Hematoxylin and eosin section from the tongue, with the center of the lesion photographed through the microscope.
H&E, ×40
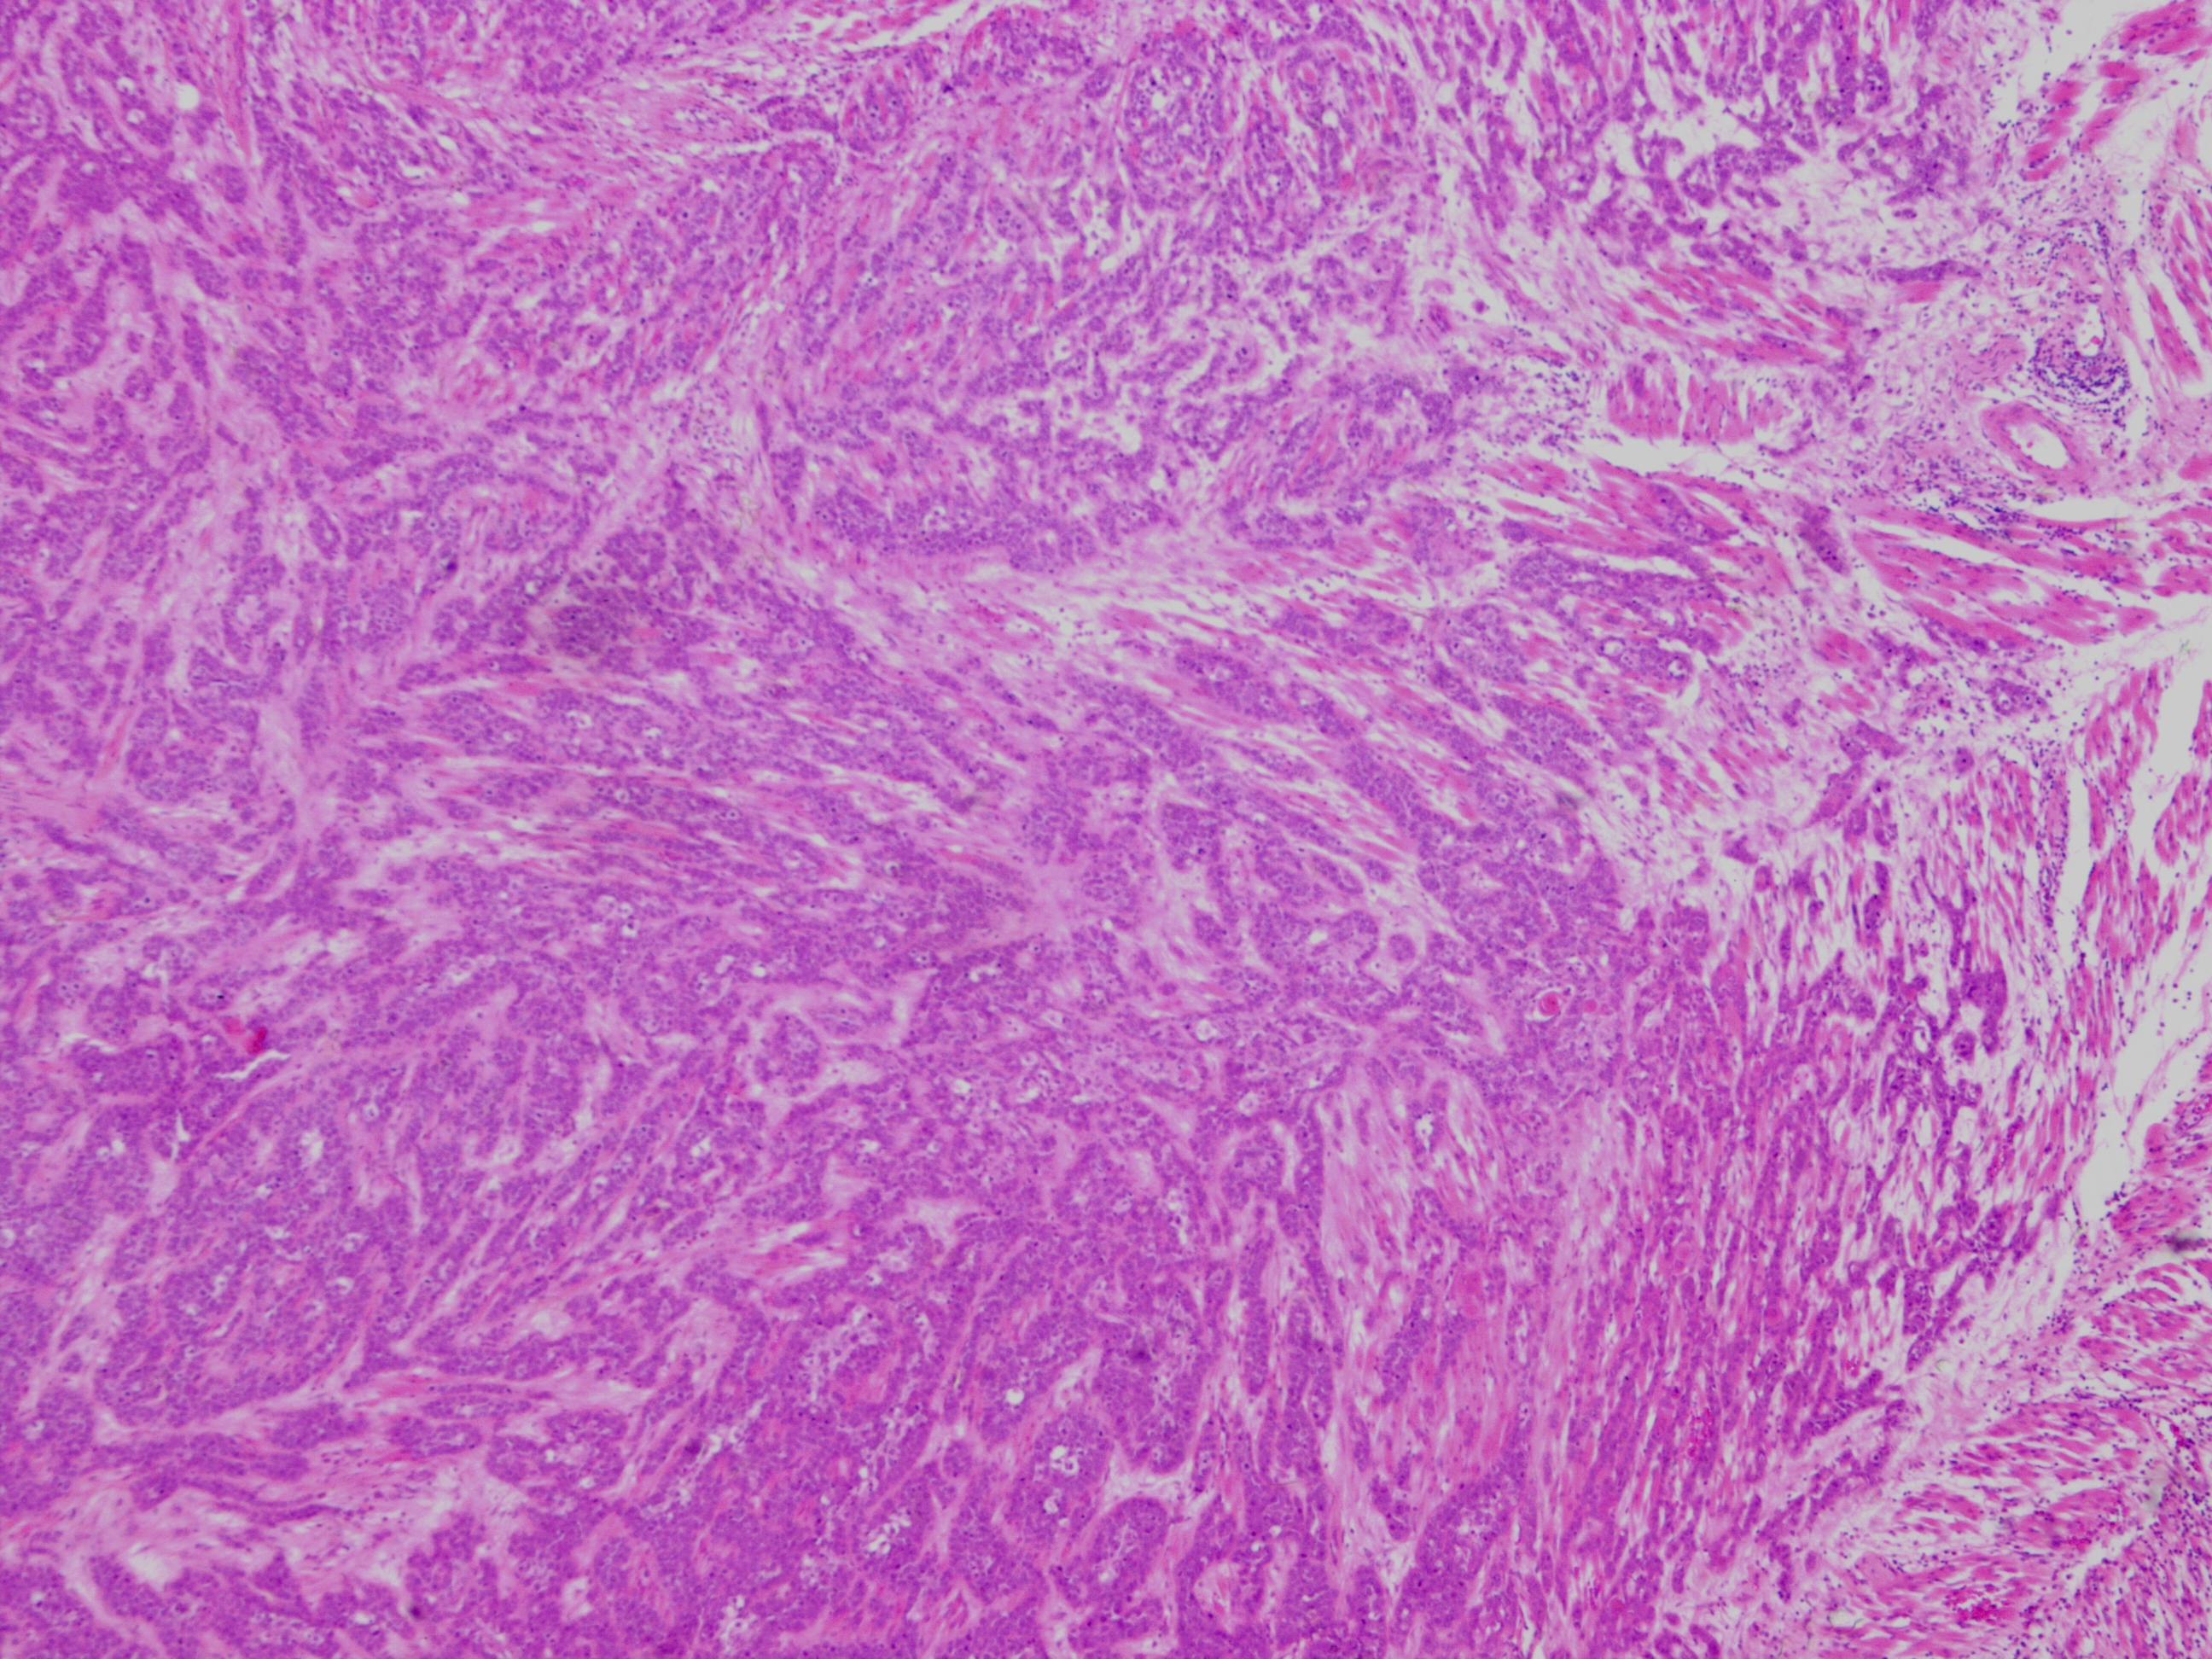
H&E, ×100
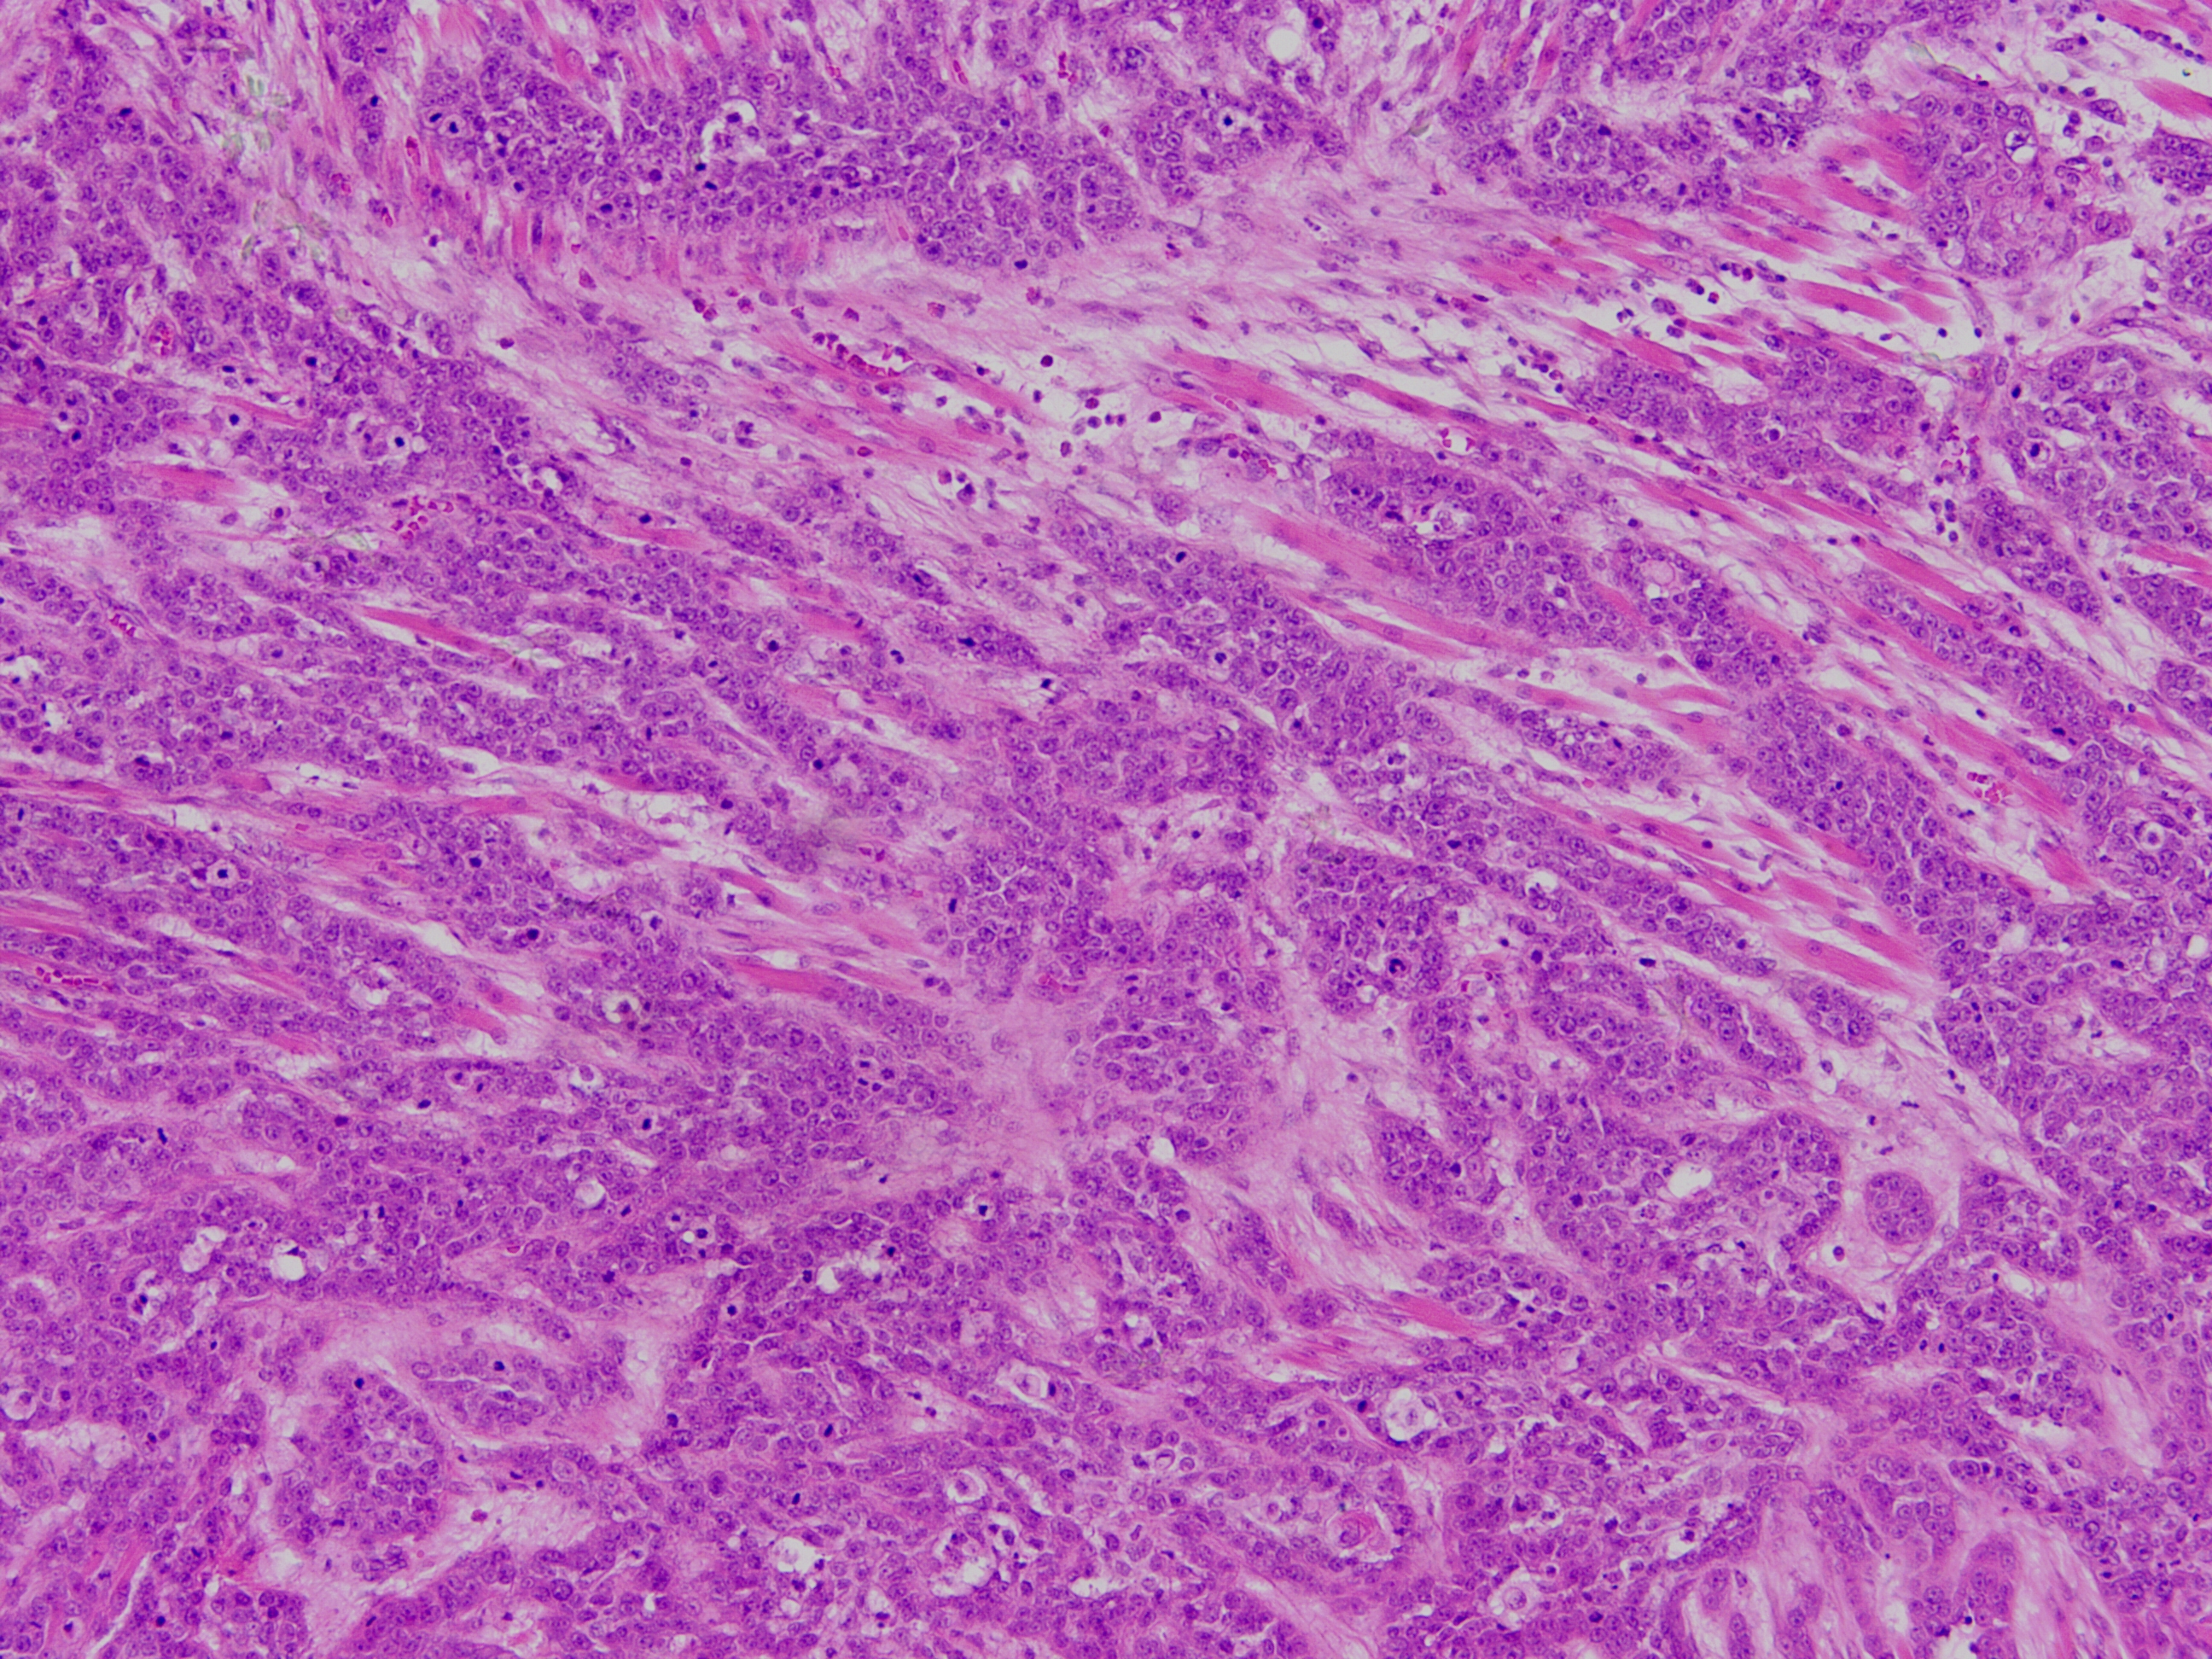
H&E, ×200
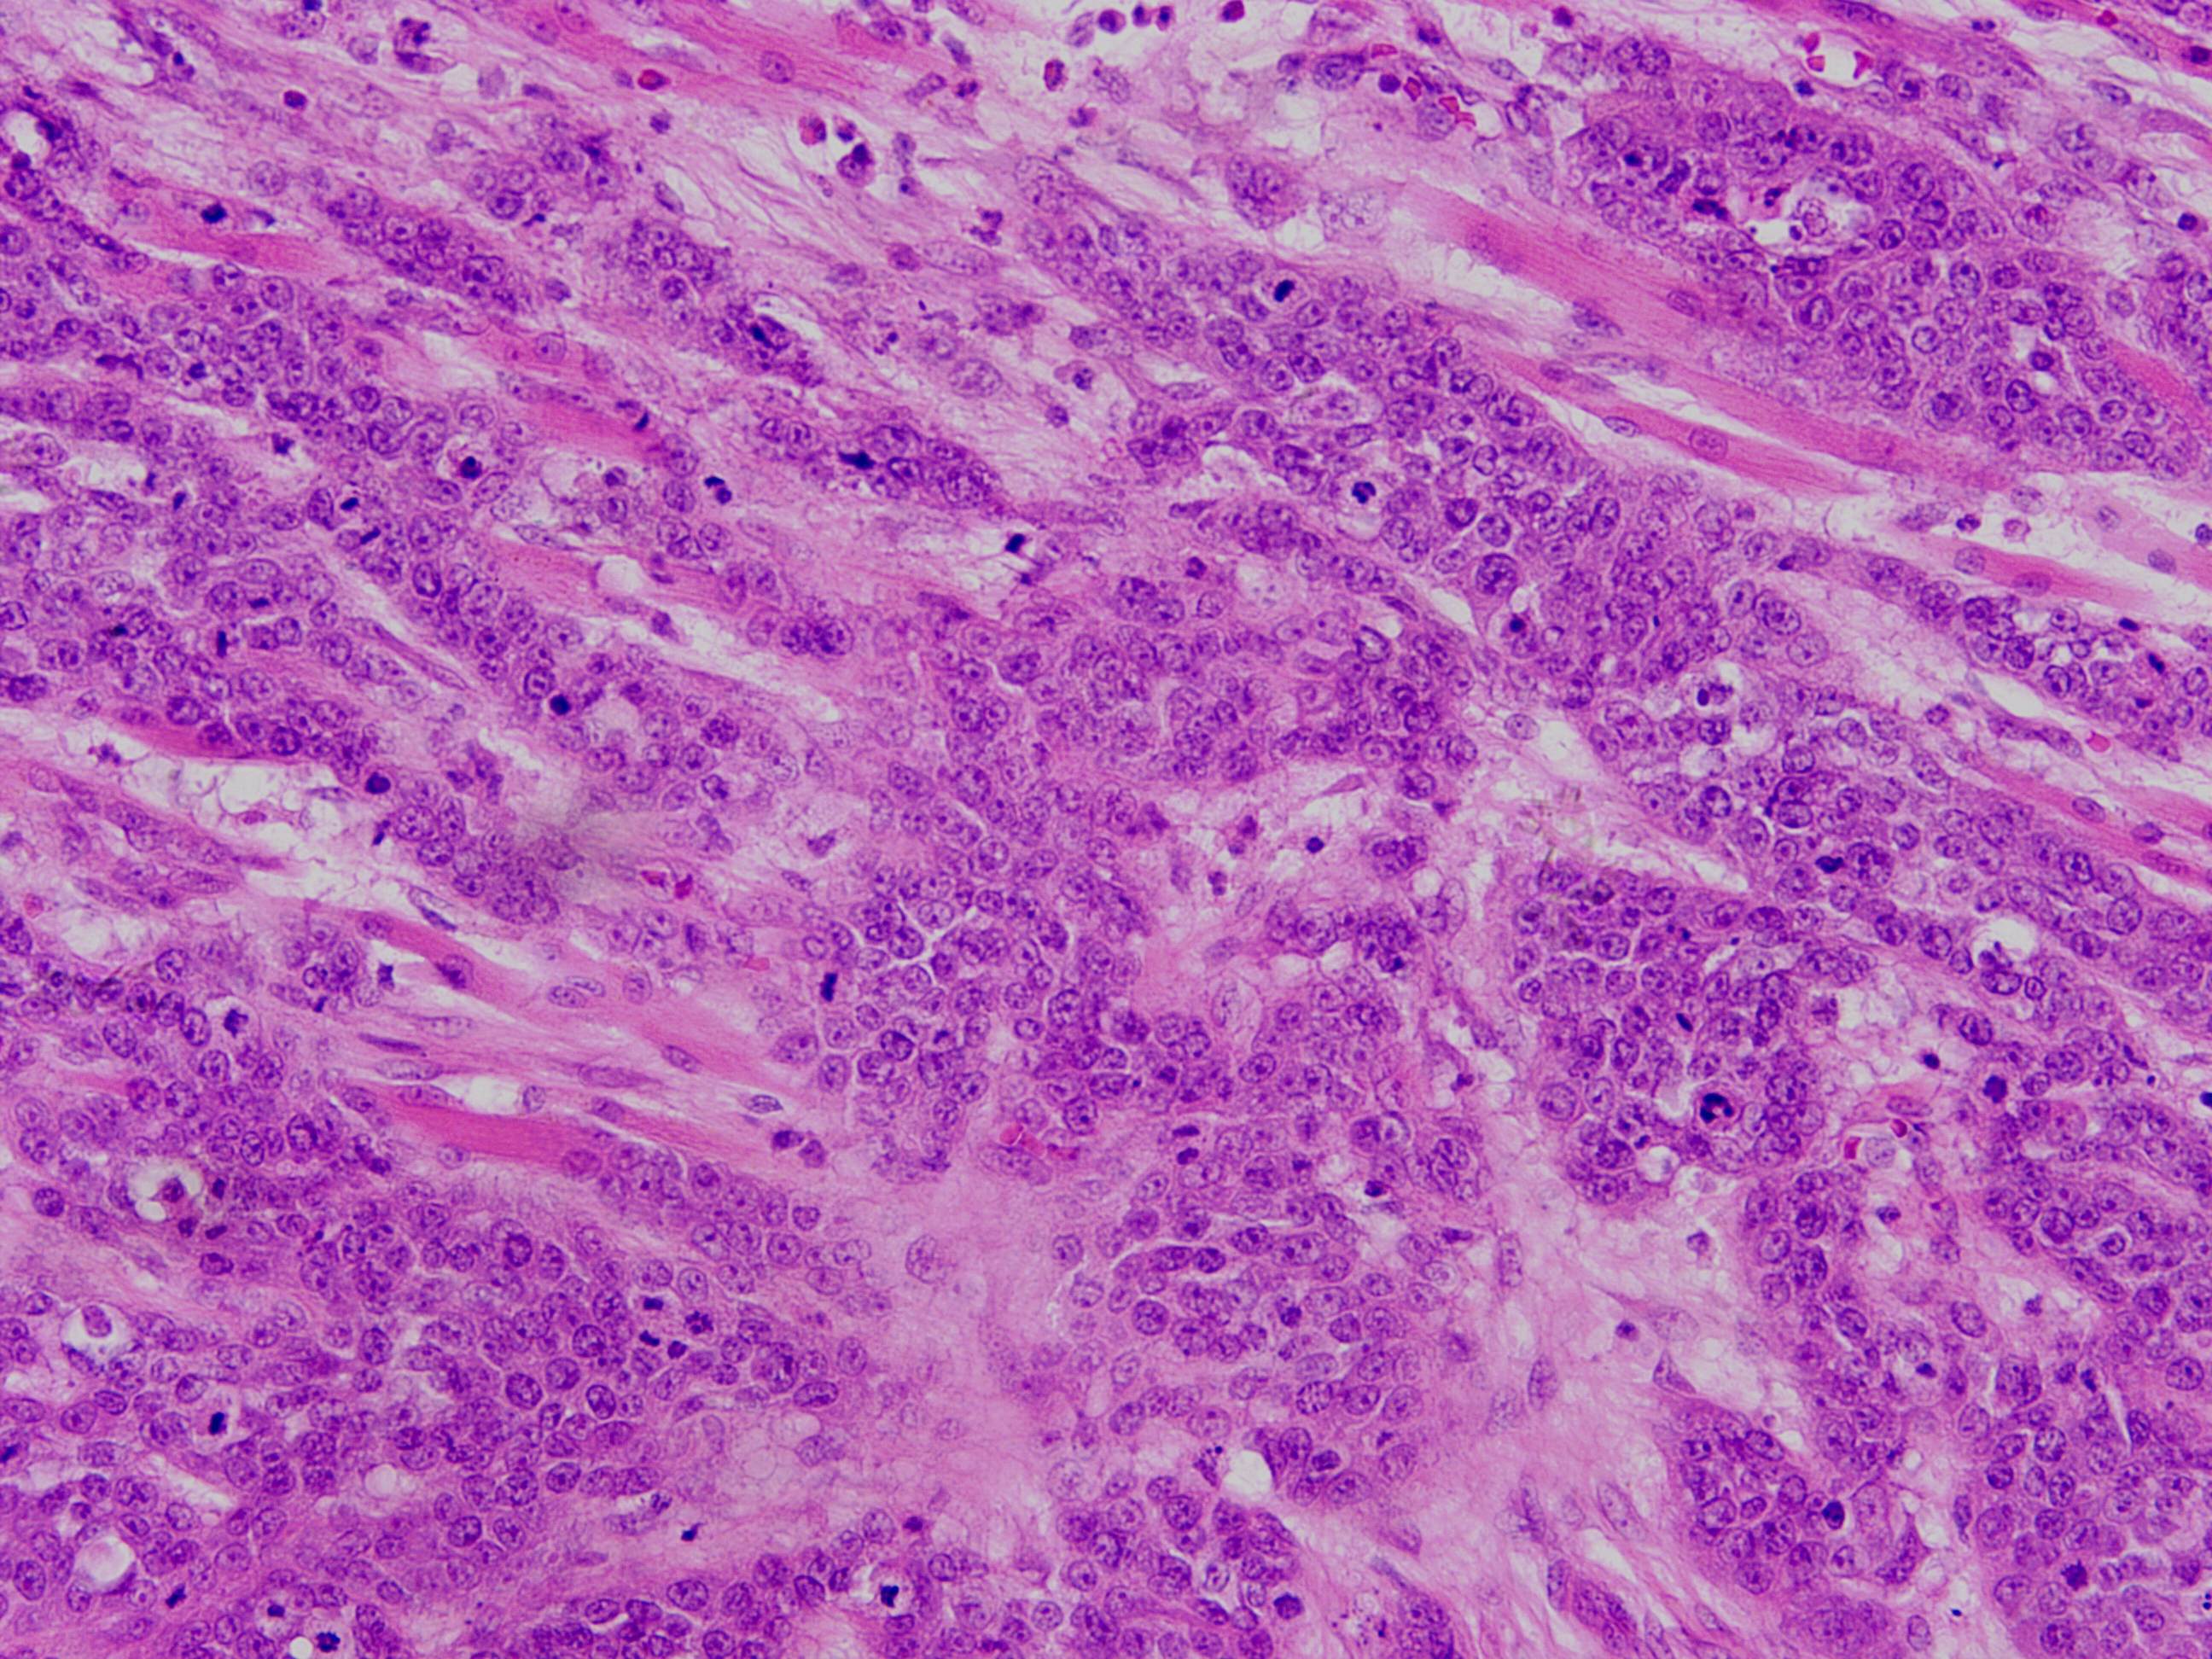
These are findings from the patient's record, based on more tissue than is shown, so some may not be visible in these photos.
Diagnosis: oral squamous cell carcinoma
Differentiation: moderately differentiated
Vascular invasion: none recorded
Perineural invasion (PNI): none recorded
Lymph node metastasis: none recorded
Resection margin: clear of tumor